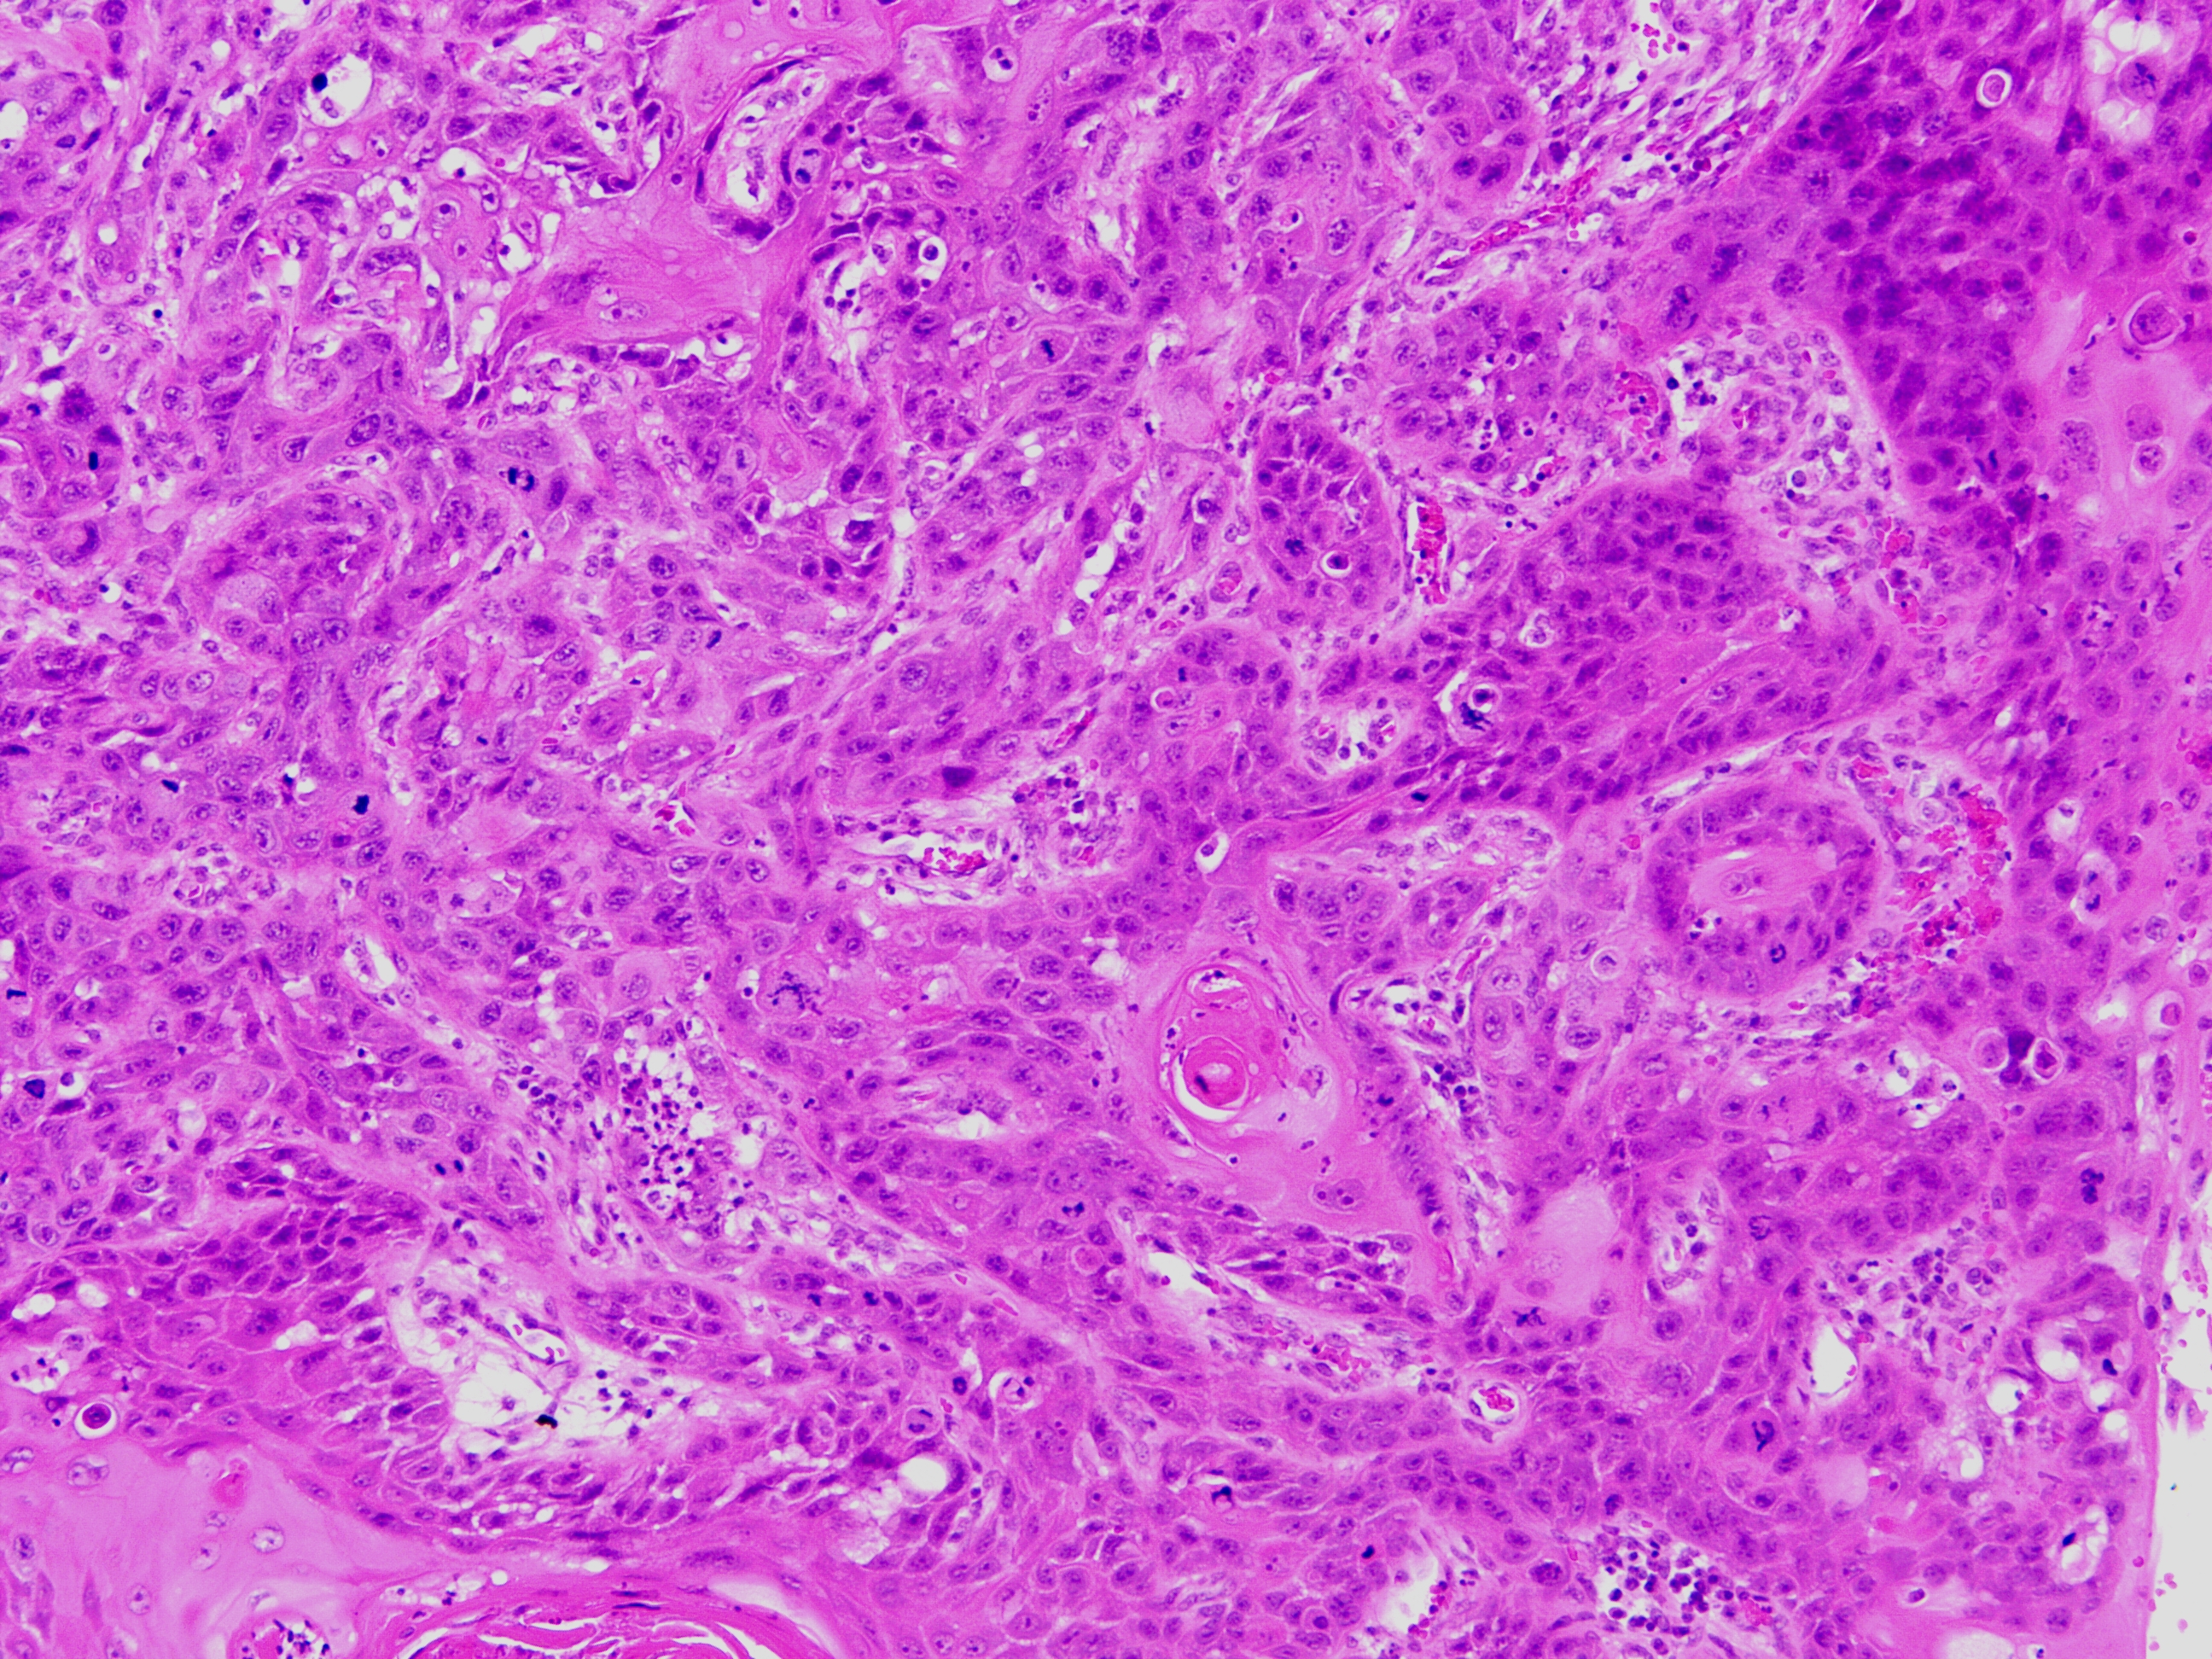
(H&E, 10x objective)
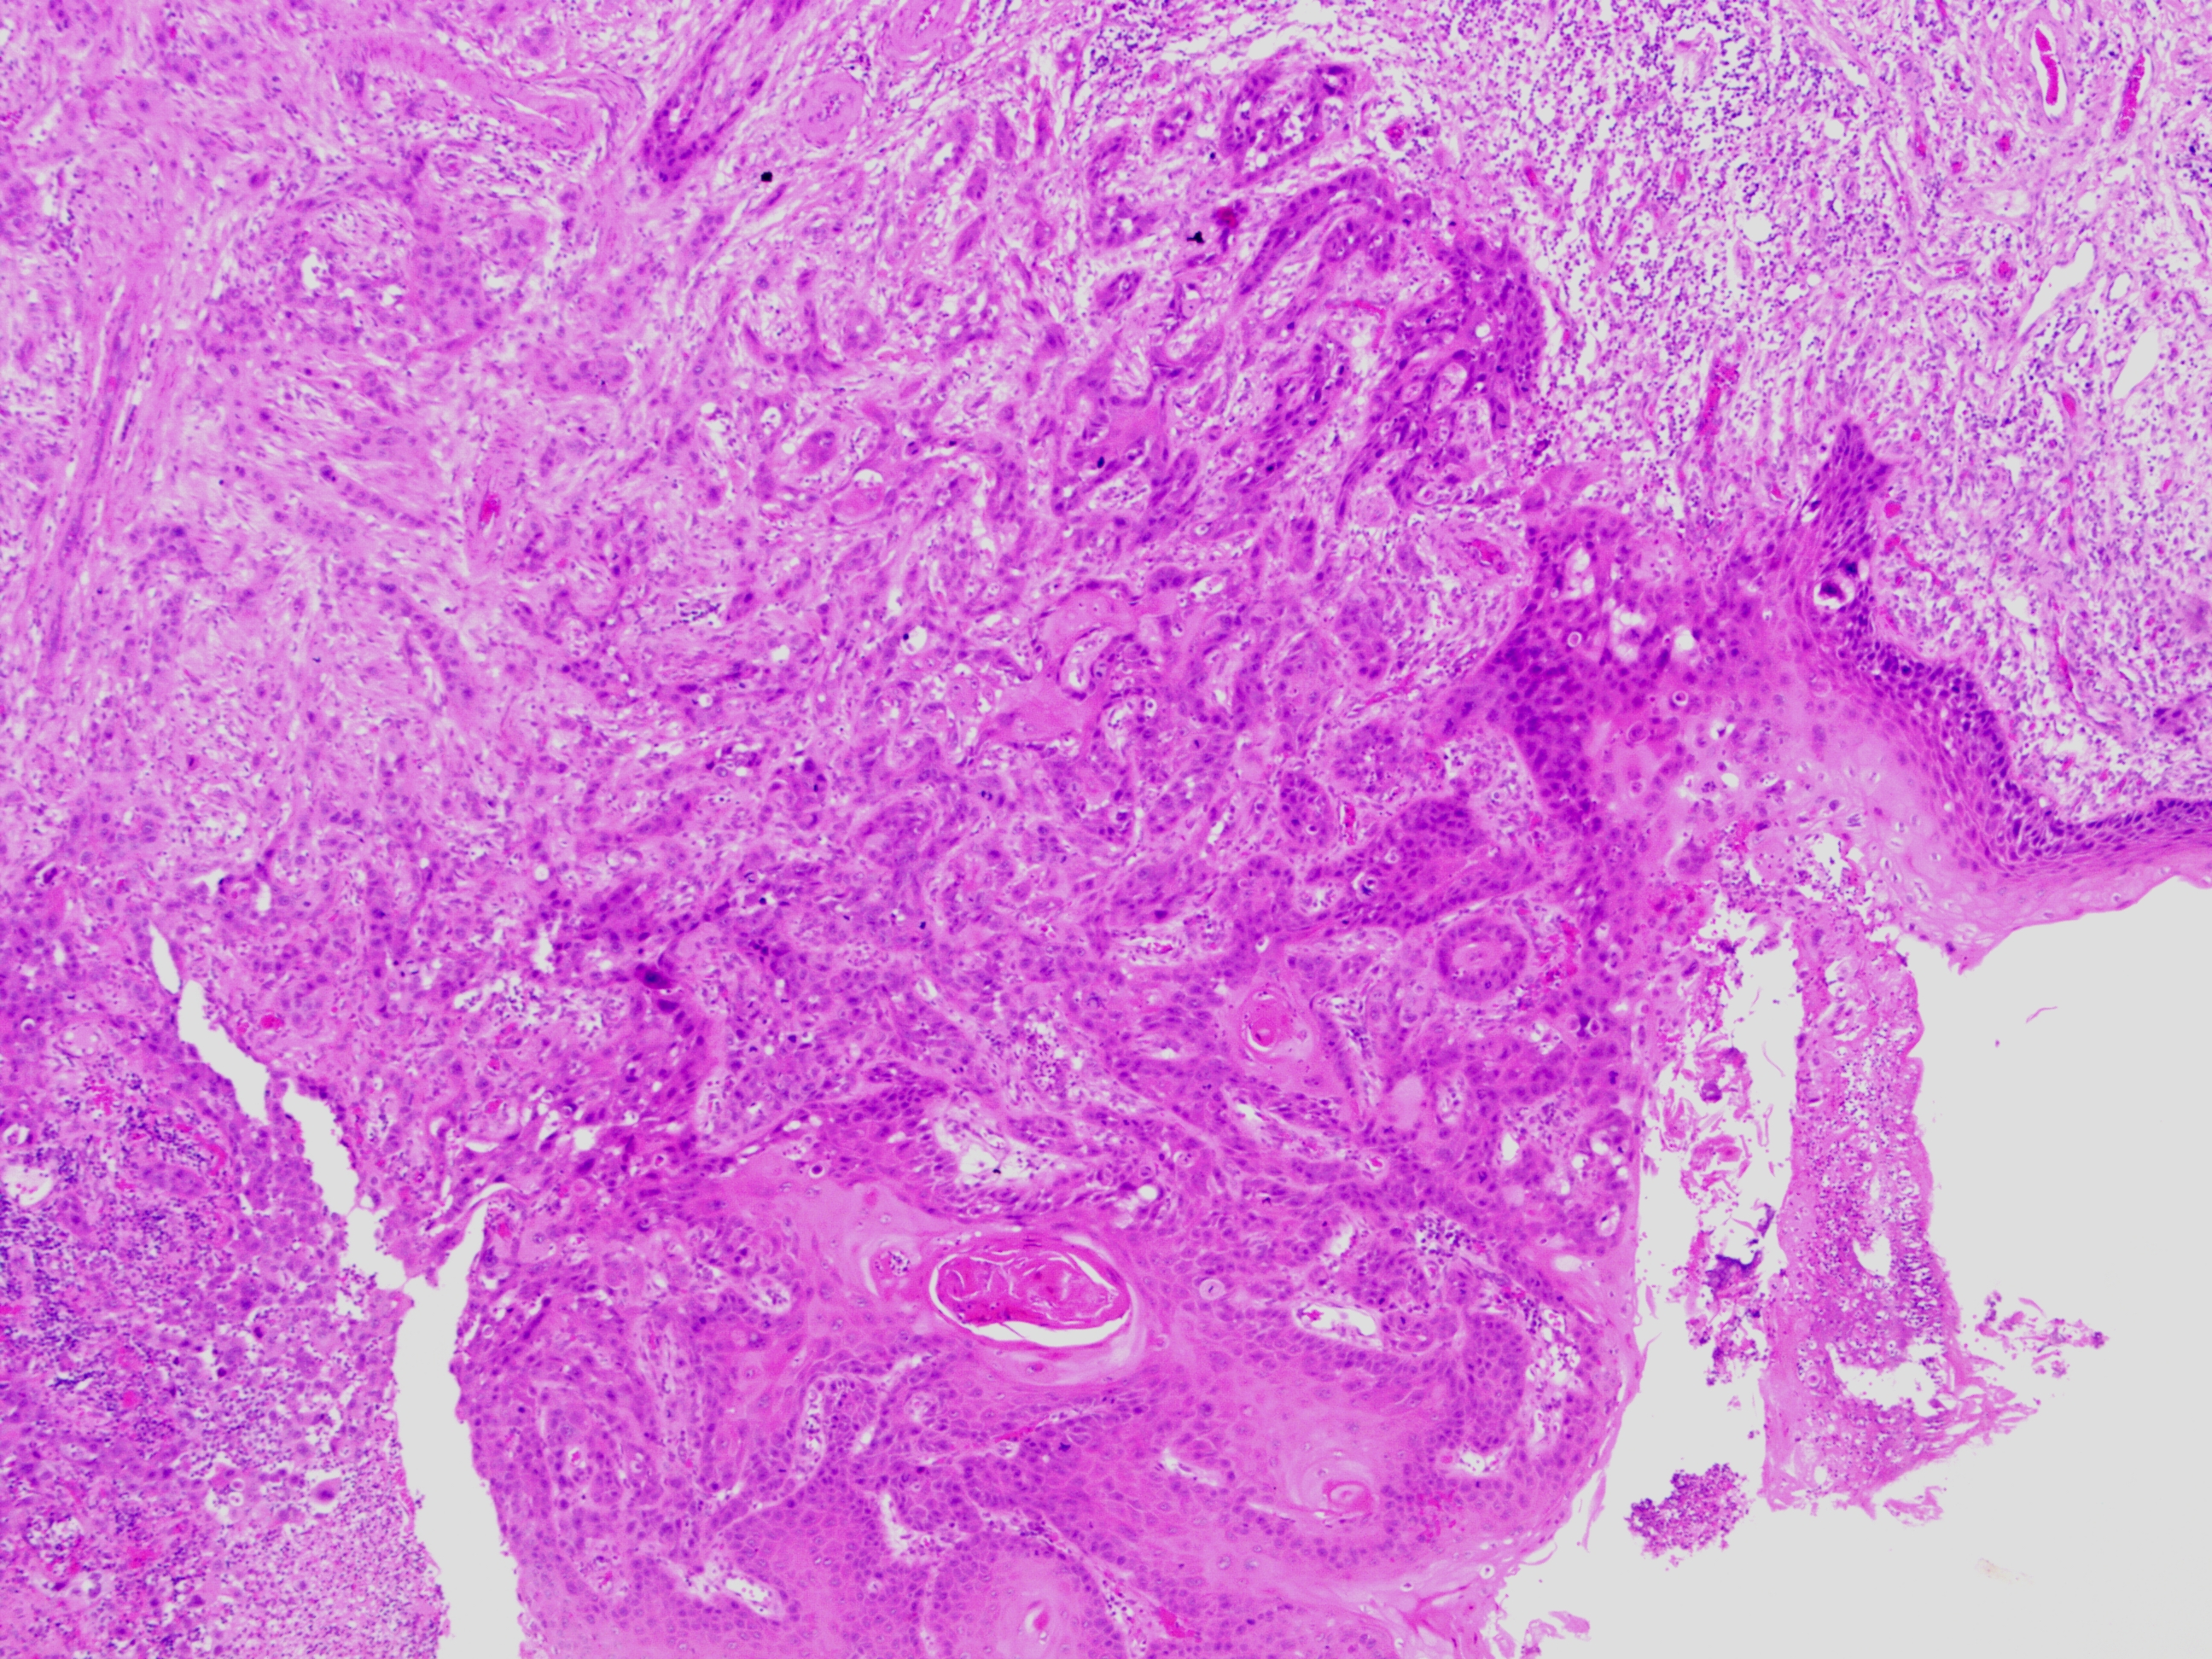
(H&E, 4x objective)
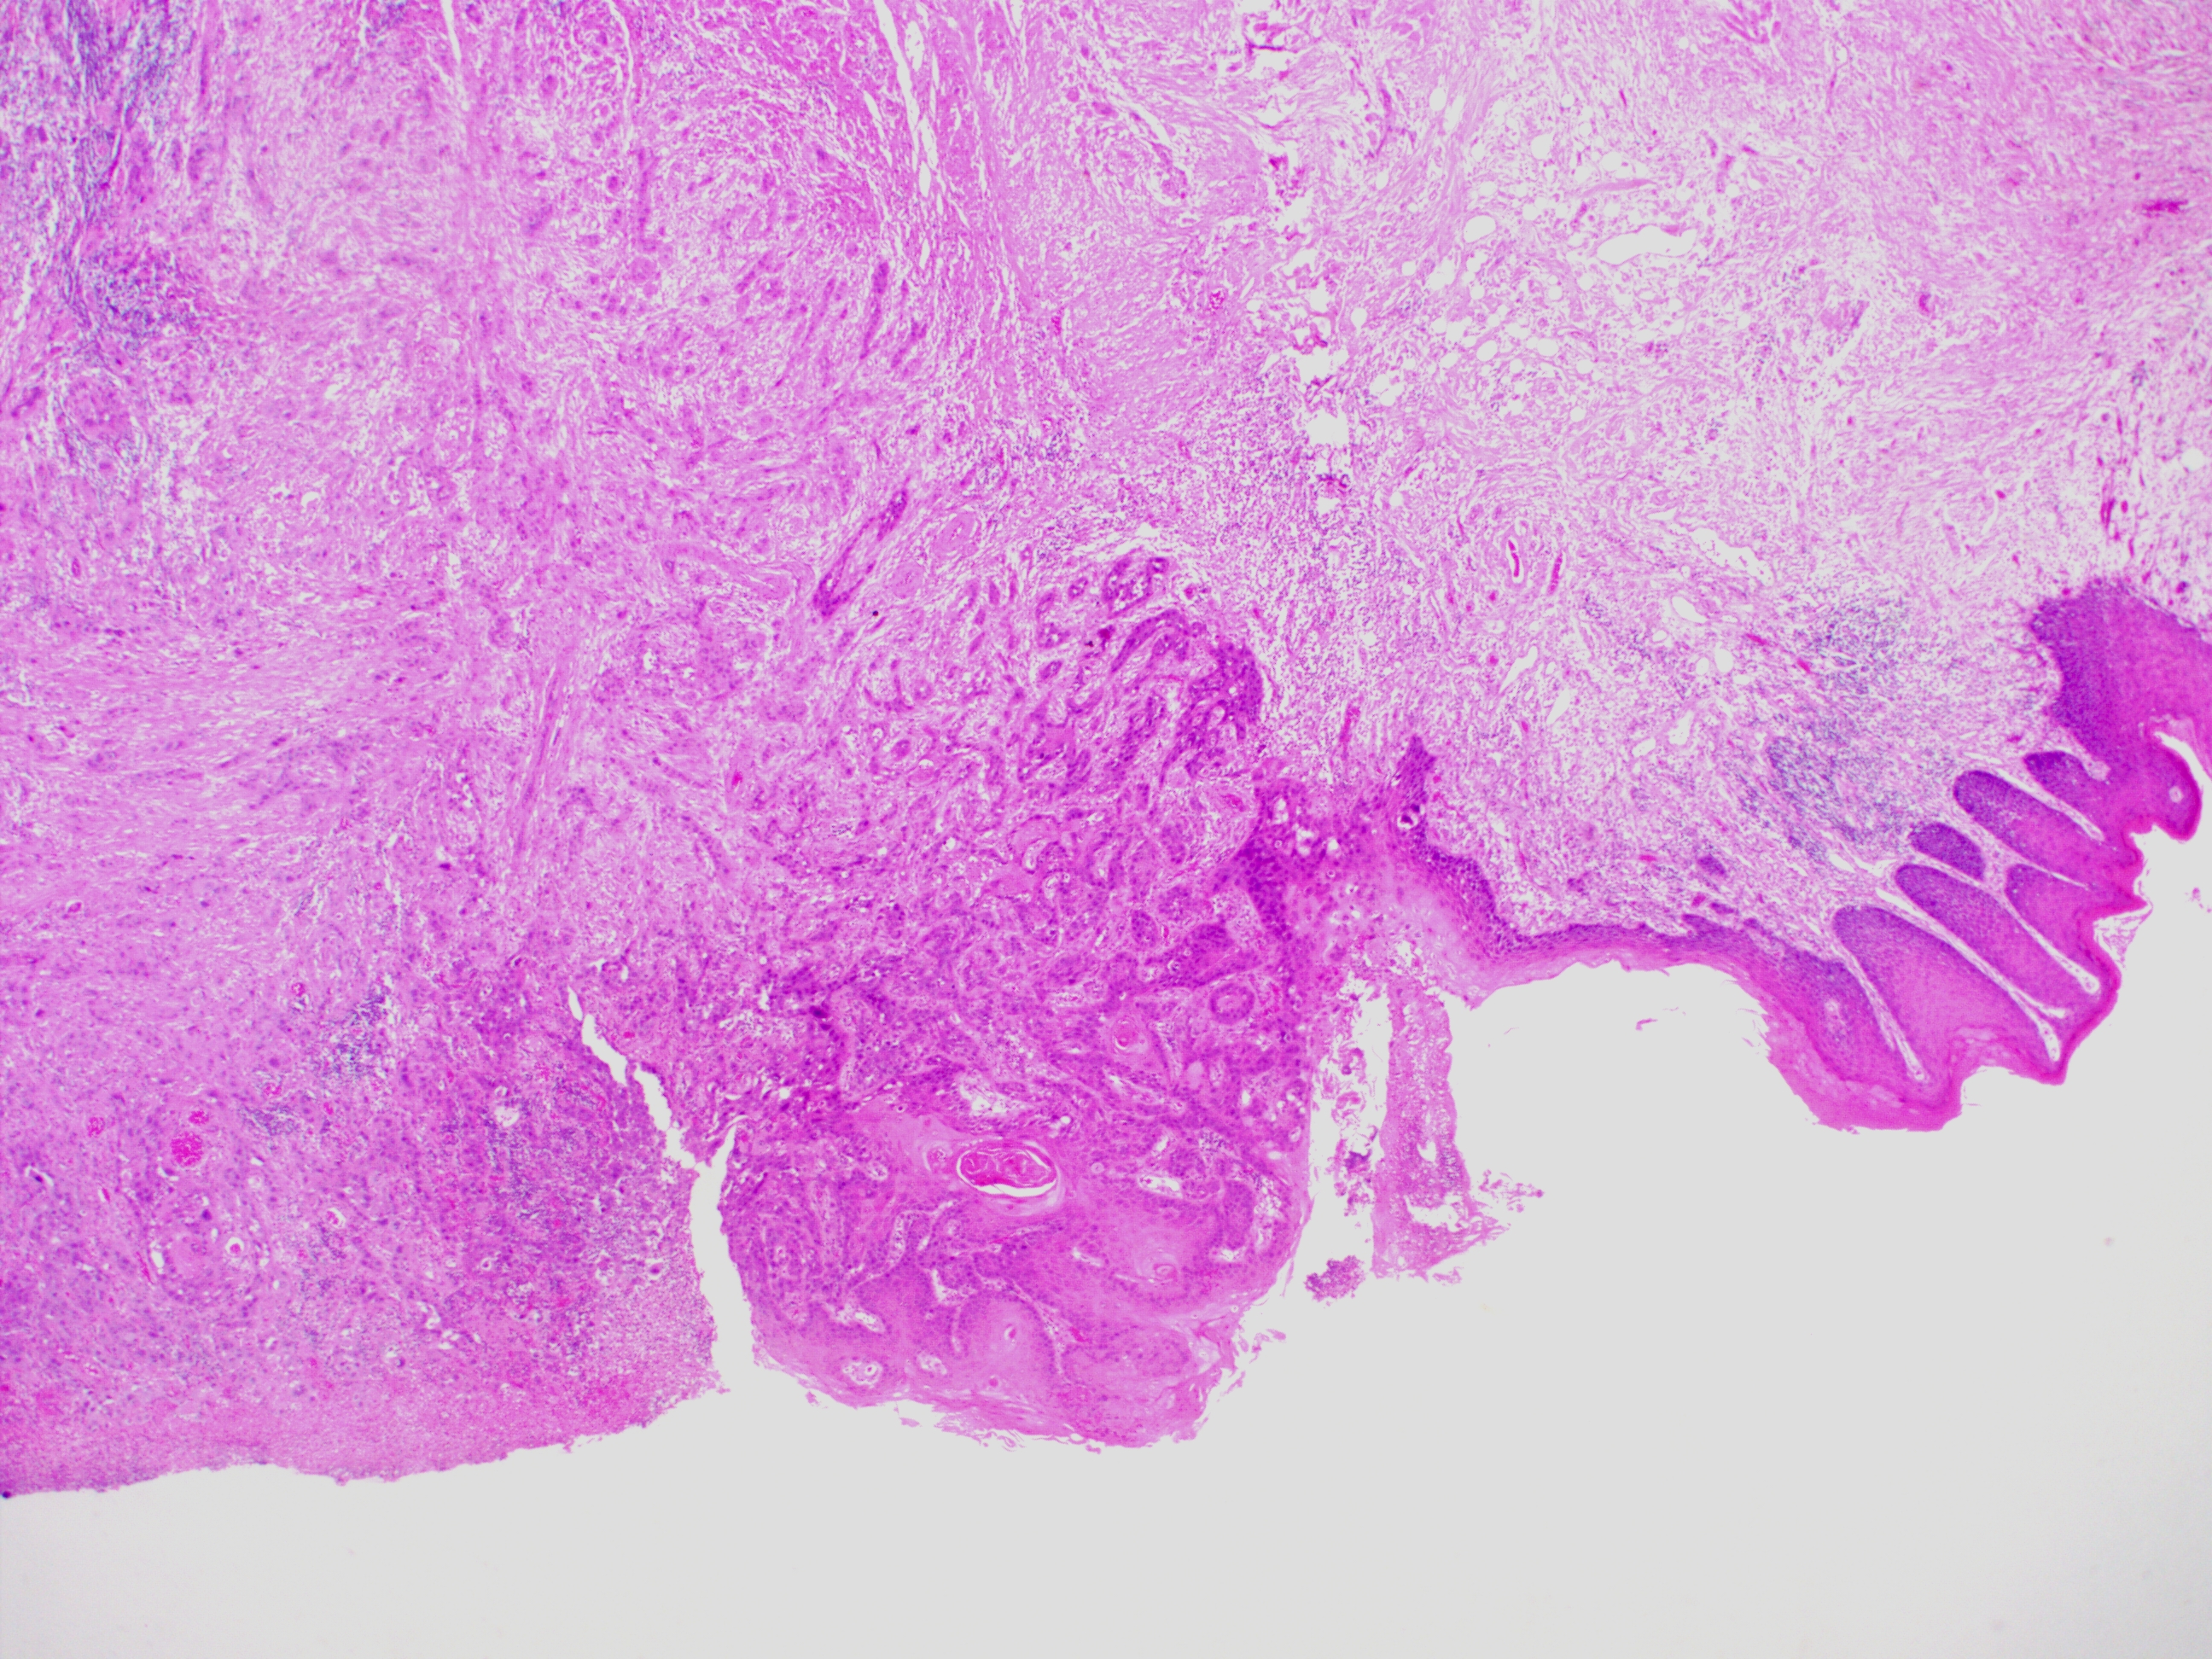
(H&E, 2x objective)
Formalin-fixed, paraffin-embedded tissue from the gingiva or jaw, stained with H&E; three microscope photos from the lesion.
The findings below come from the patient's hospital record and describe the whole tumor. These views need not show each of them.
Pathology gave a diagnosis of poorly differentiated squamous cell carcinoma (G3). The record also documents regional lymph node metastasis. There is no record of intravascular tumor emboli or perineural invasion. The resection margin was recorded as negative.